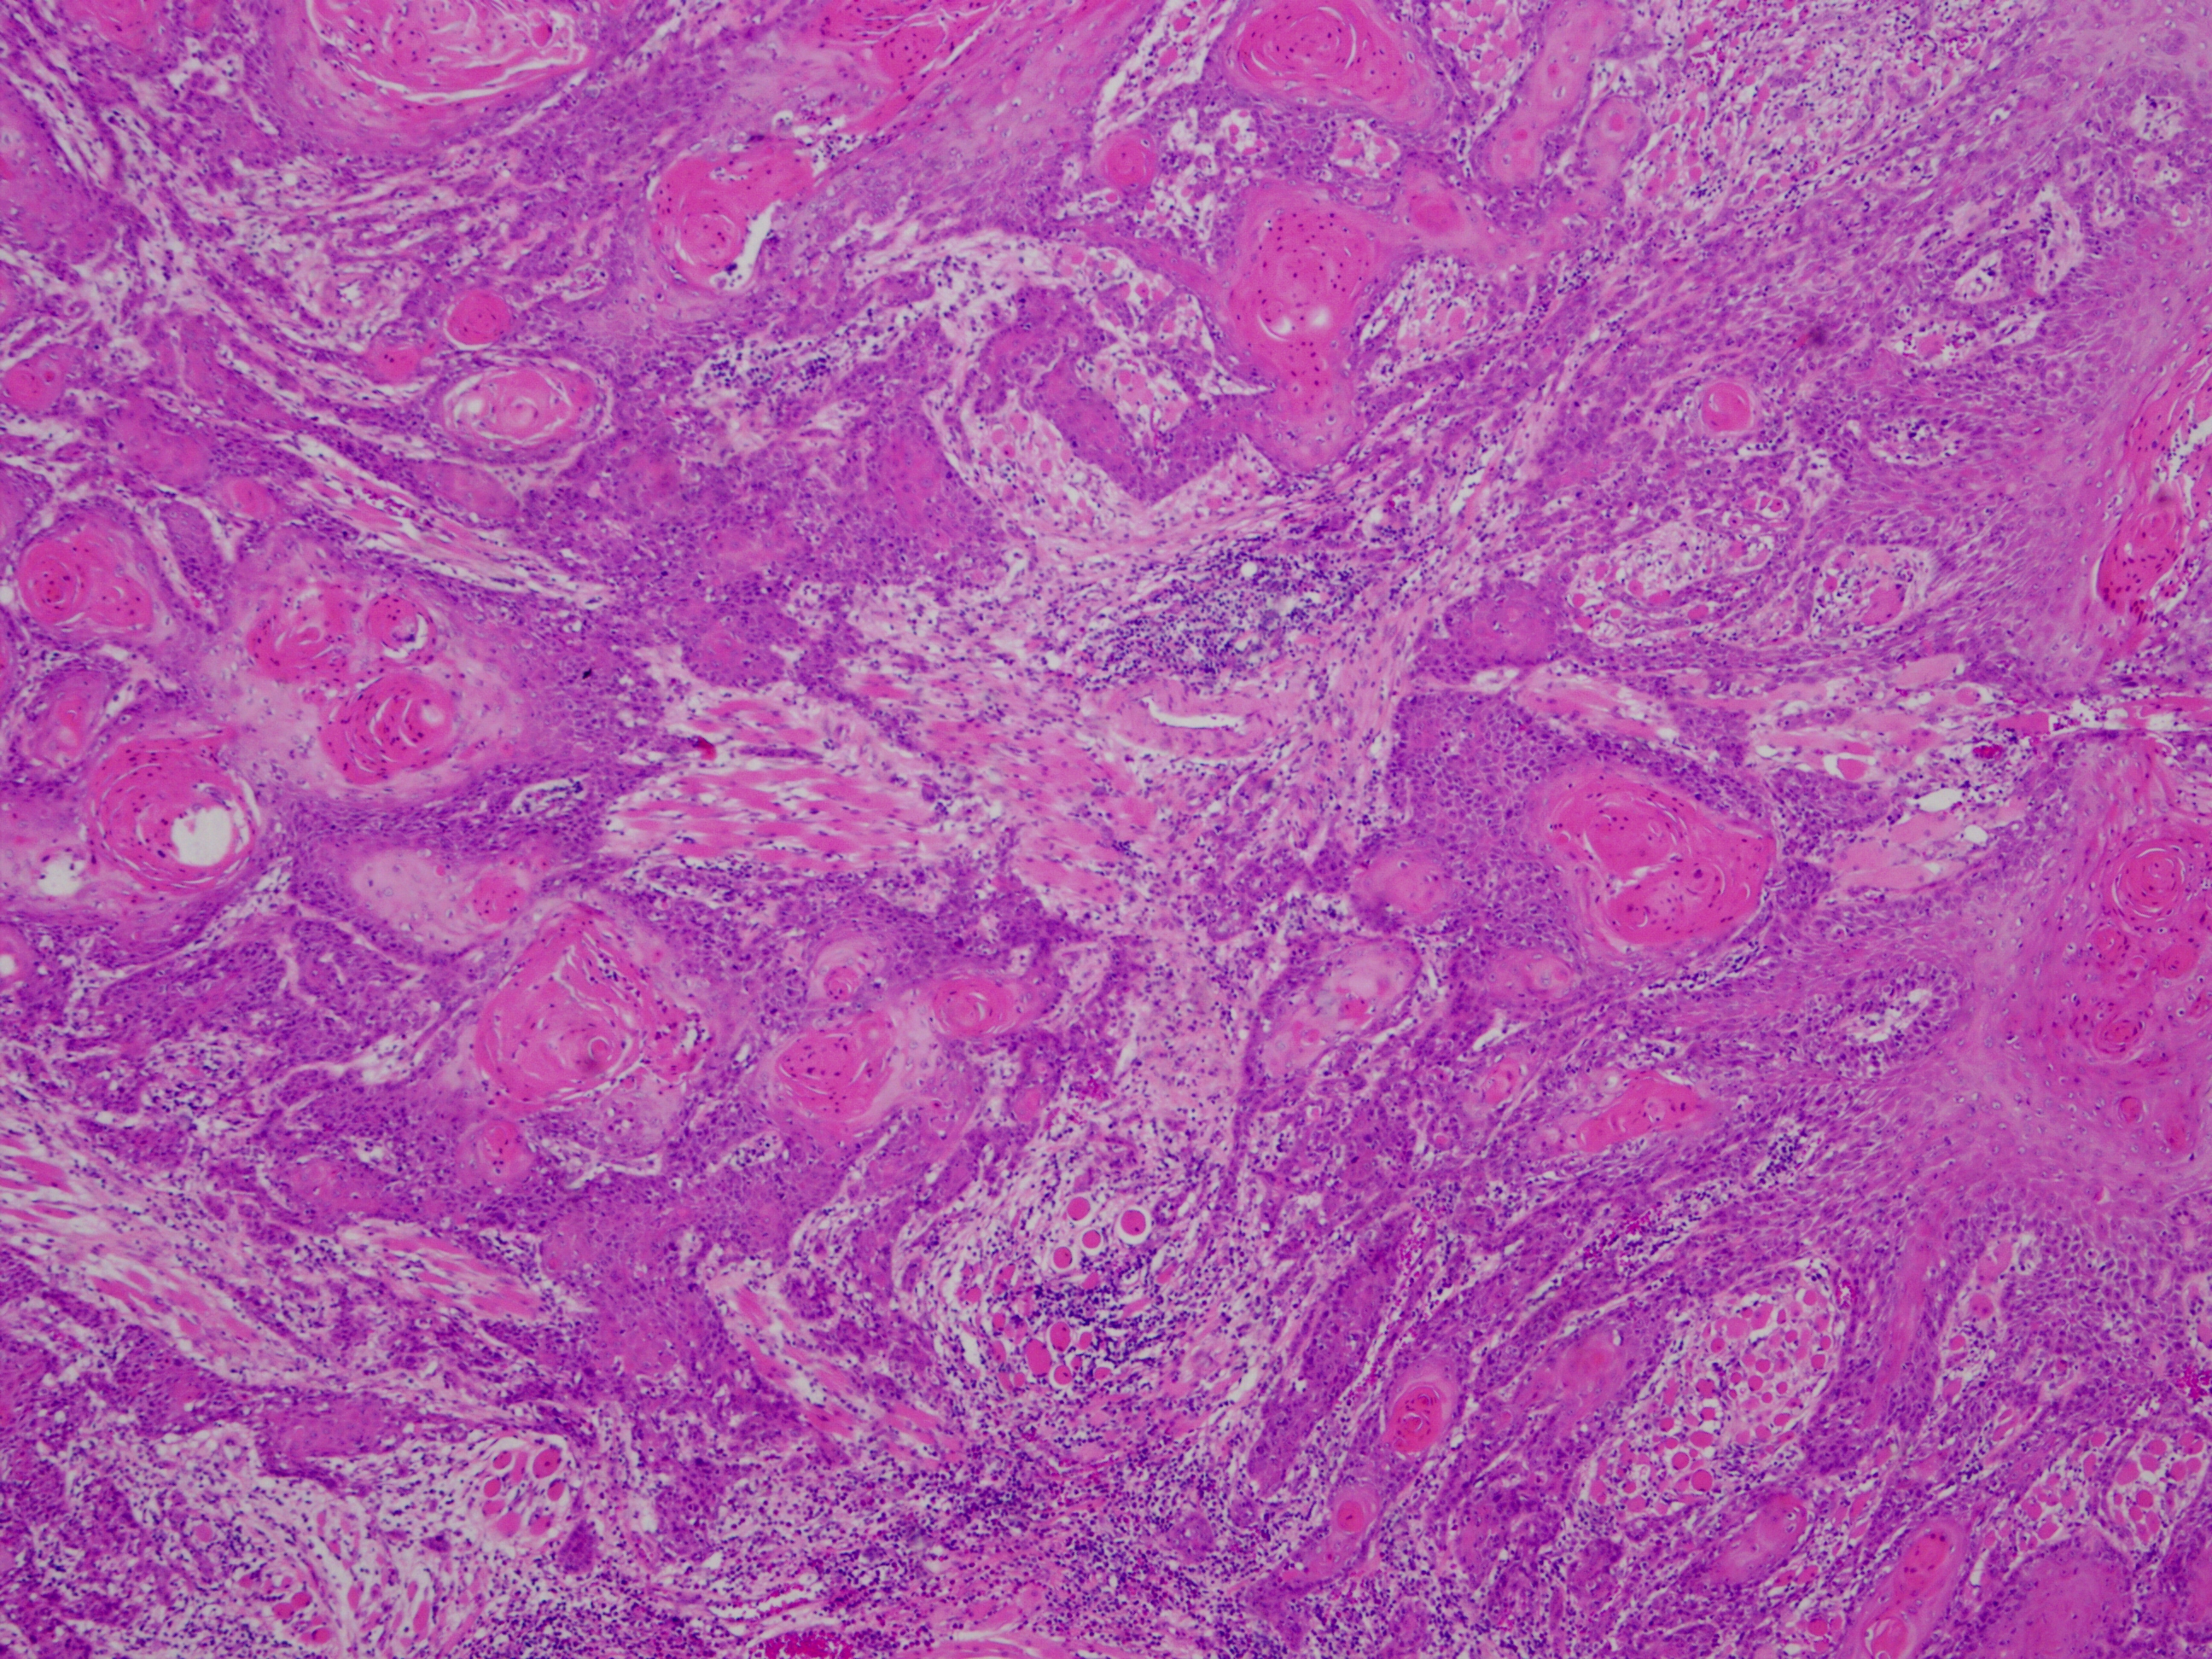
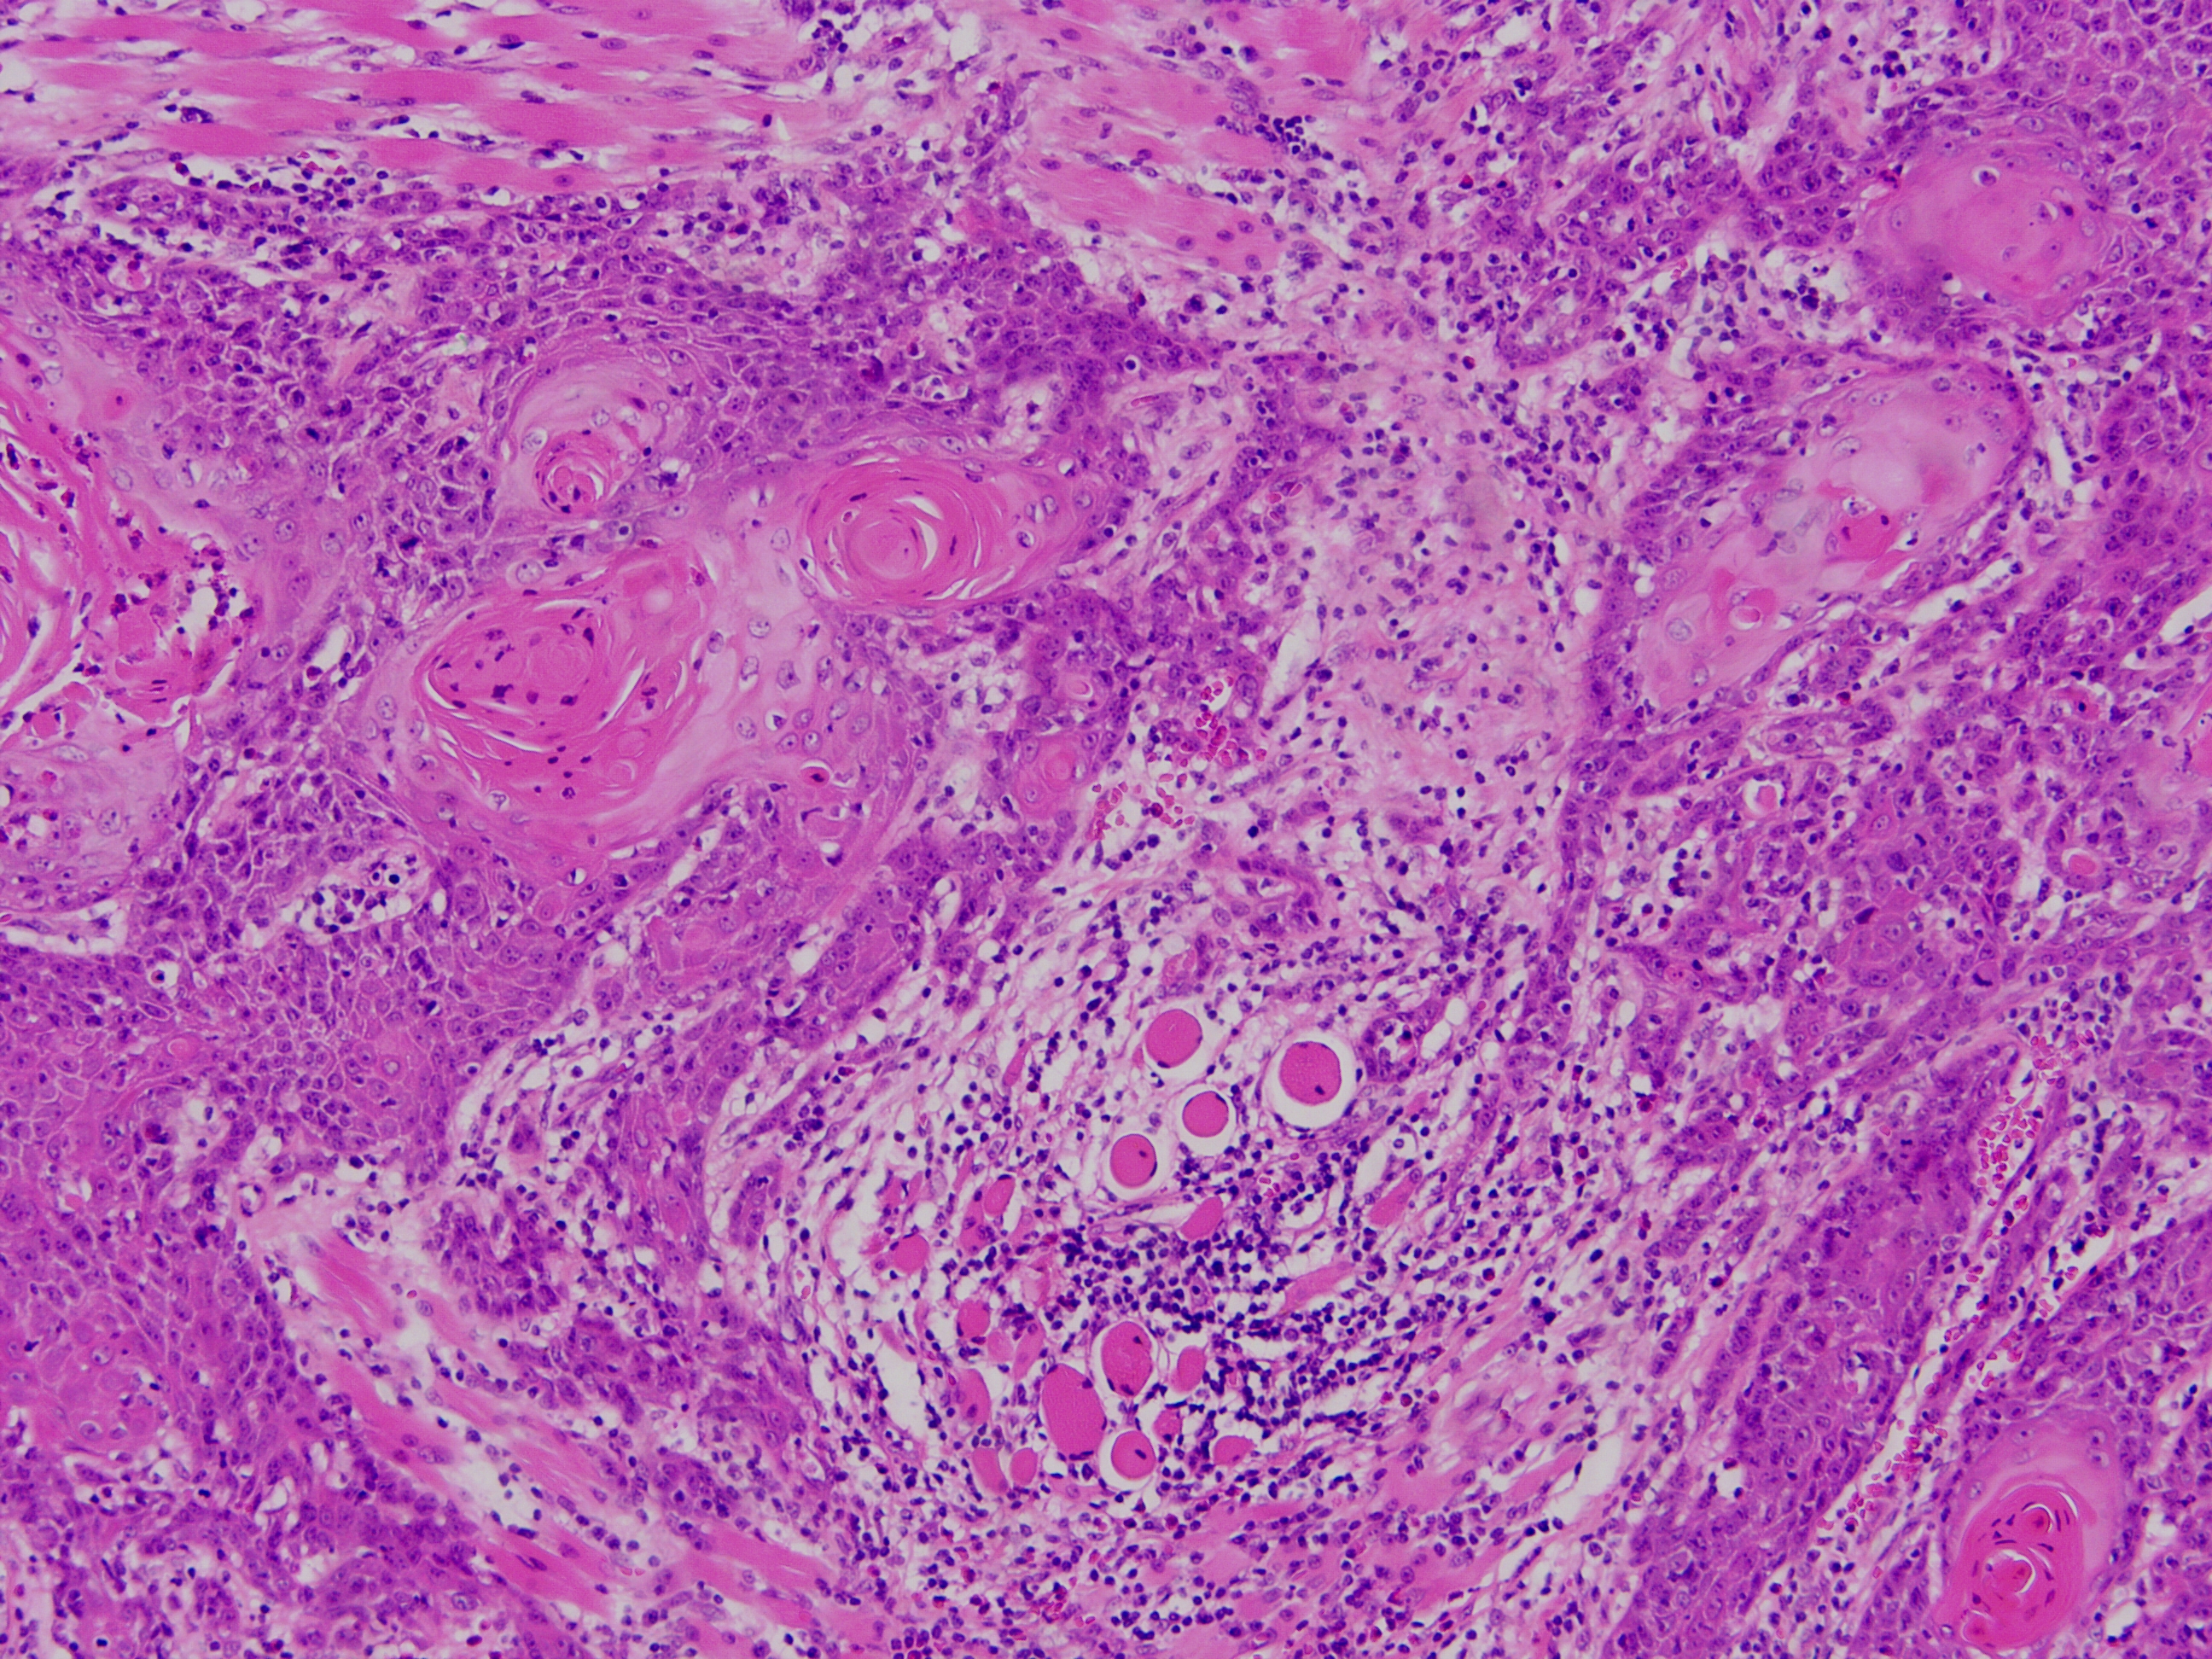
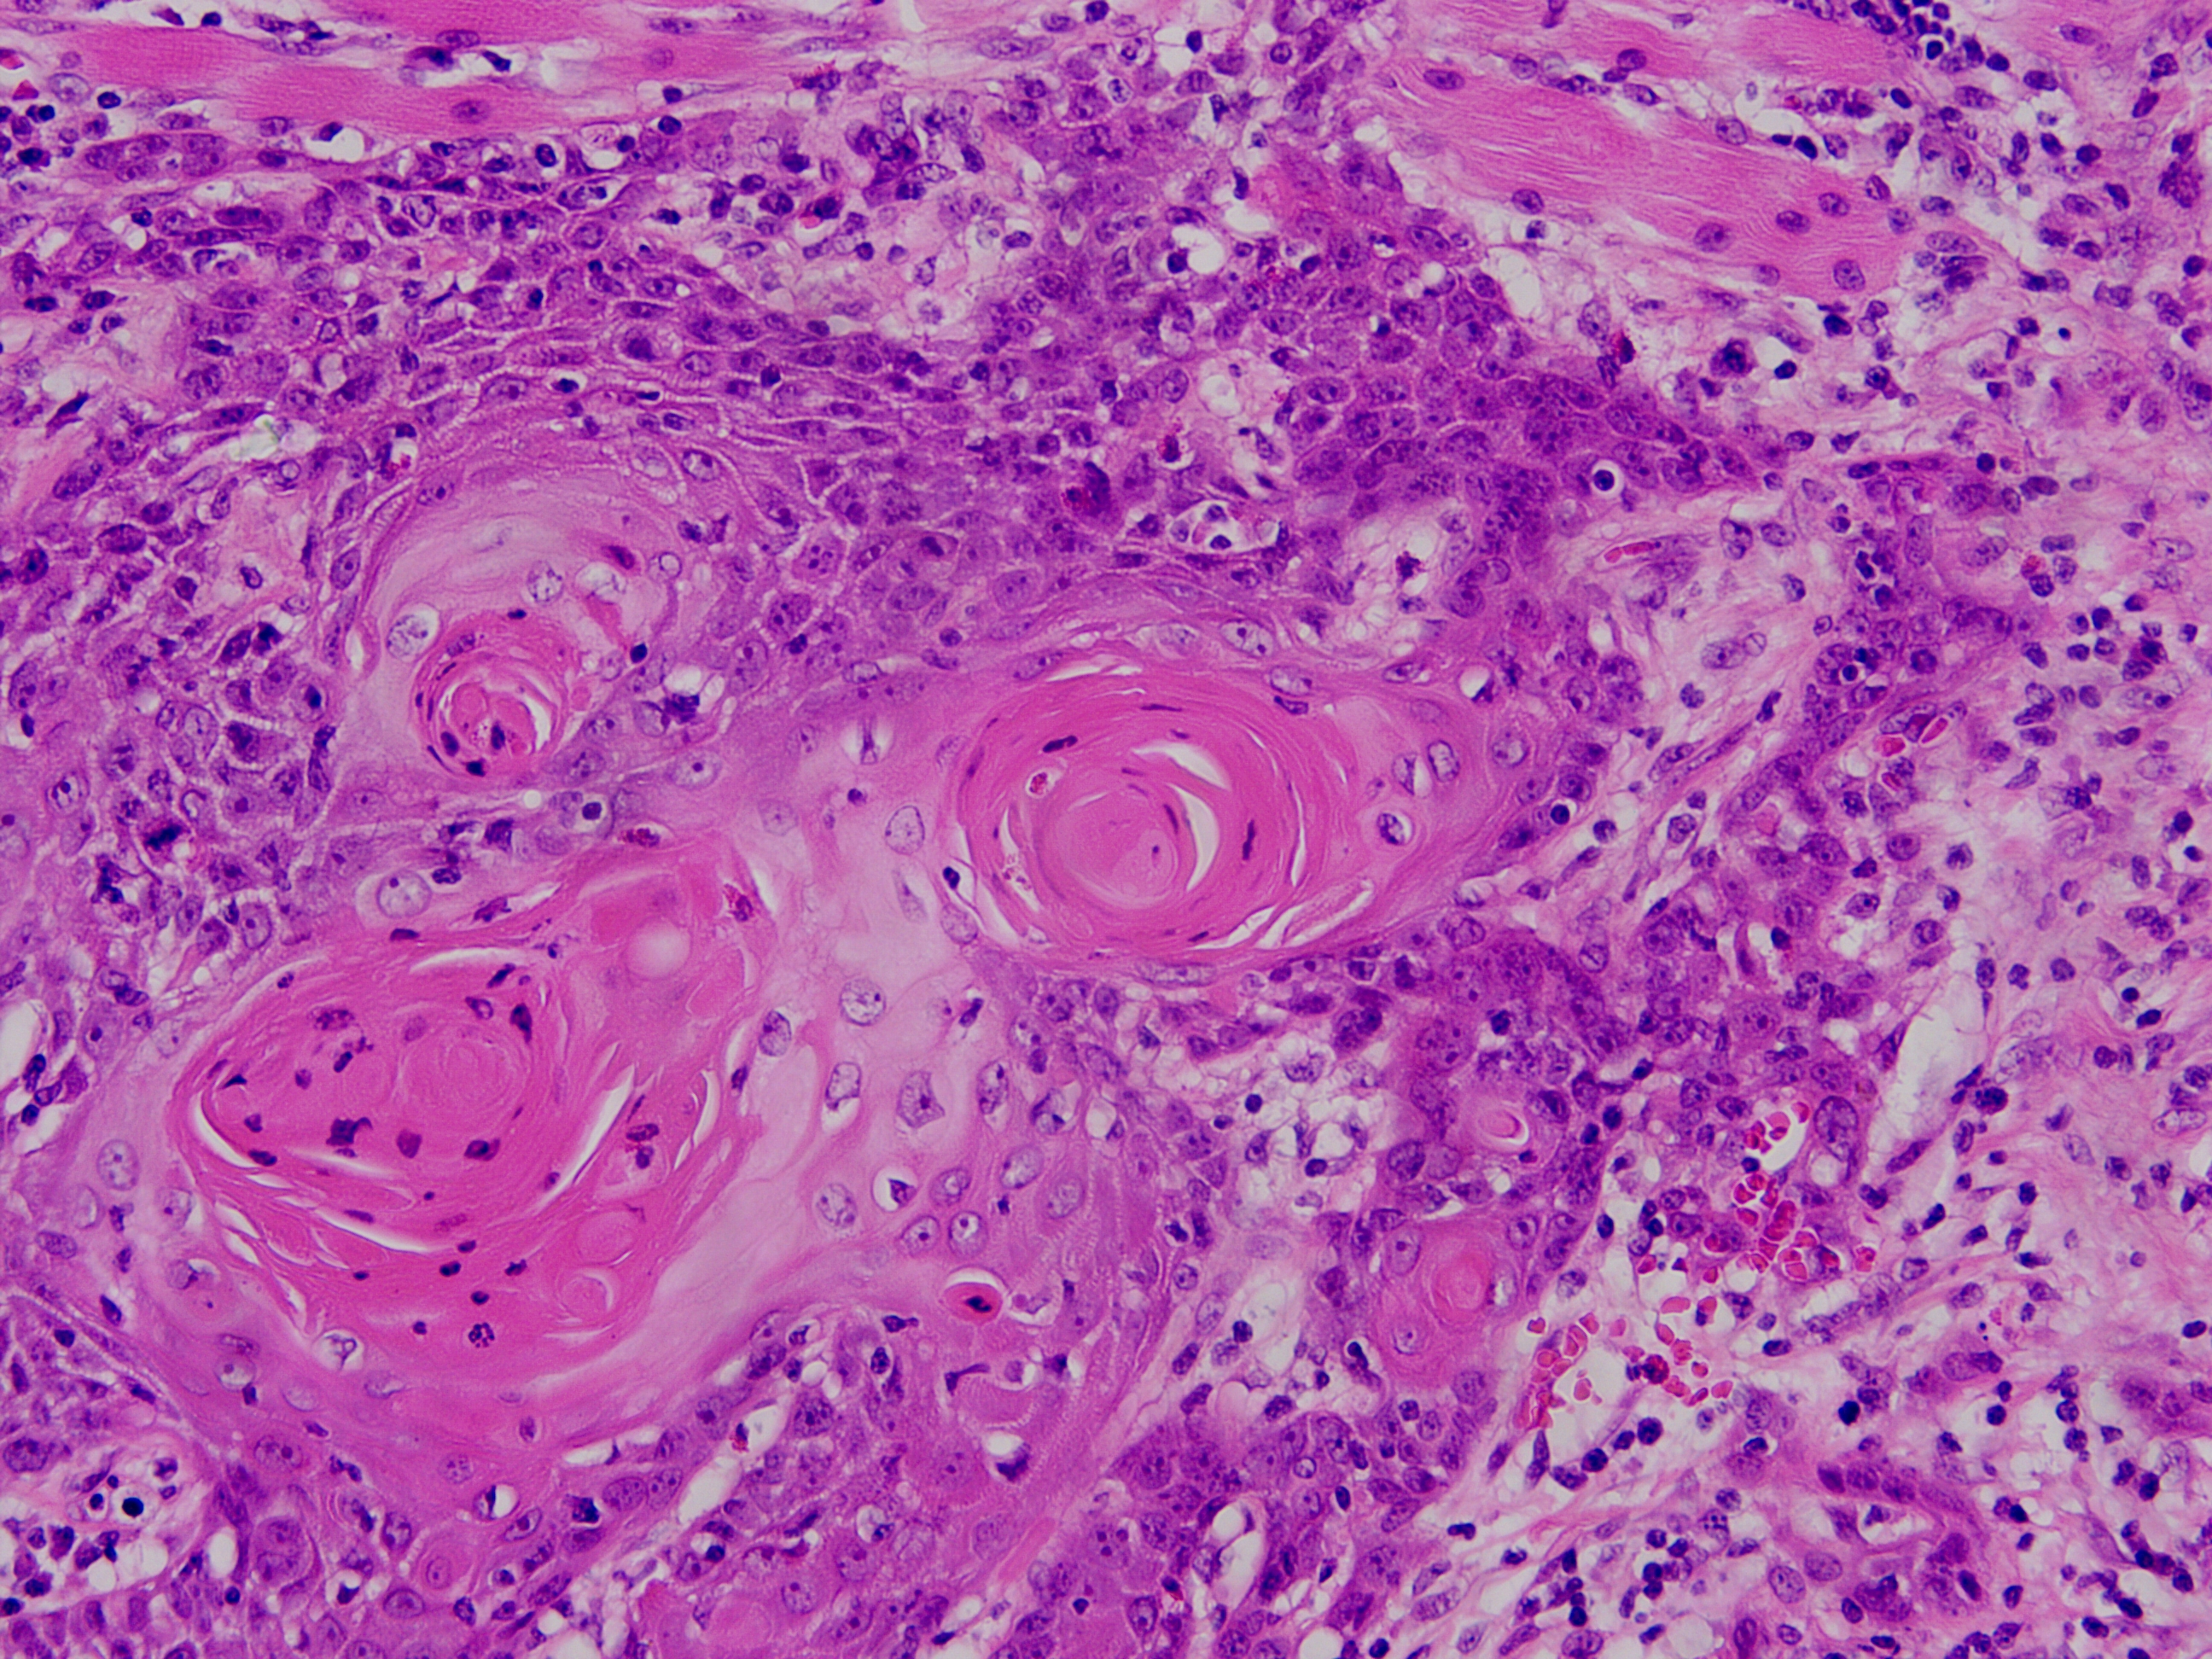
Light microscopy, hematoxylin and eosin stain, tissue from the tongue. In view is the core of the tumor using 4x, 10x and 20x objectives, in that order.
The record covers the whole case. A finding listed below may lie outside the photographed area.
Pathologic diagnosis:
Squamous cell carcinoma, moderately differentiated.
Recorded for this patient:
Recorded findings include perineural invasion and metastasis to head and neck lymph nodes. The record does not list vascular invasion. The record gives the resection margin as negative.